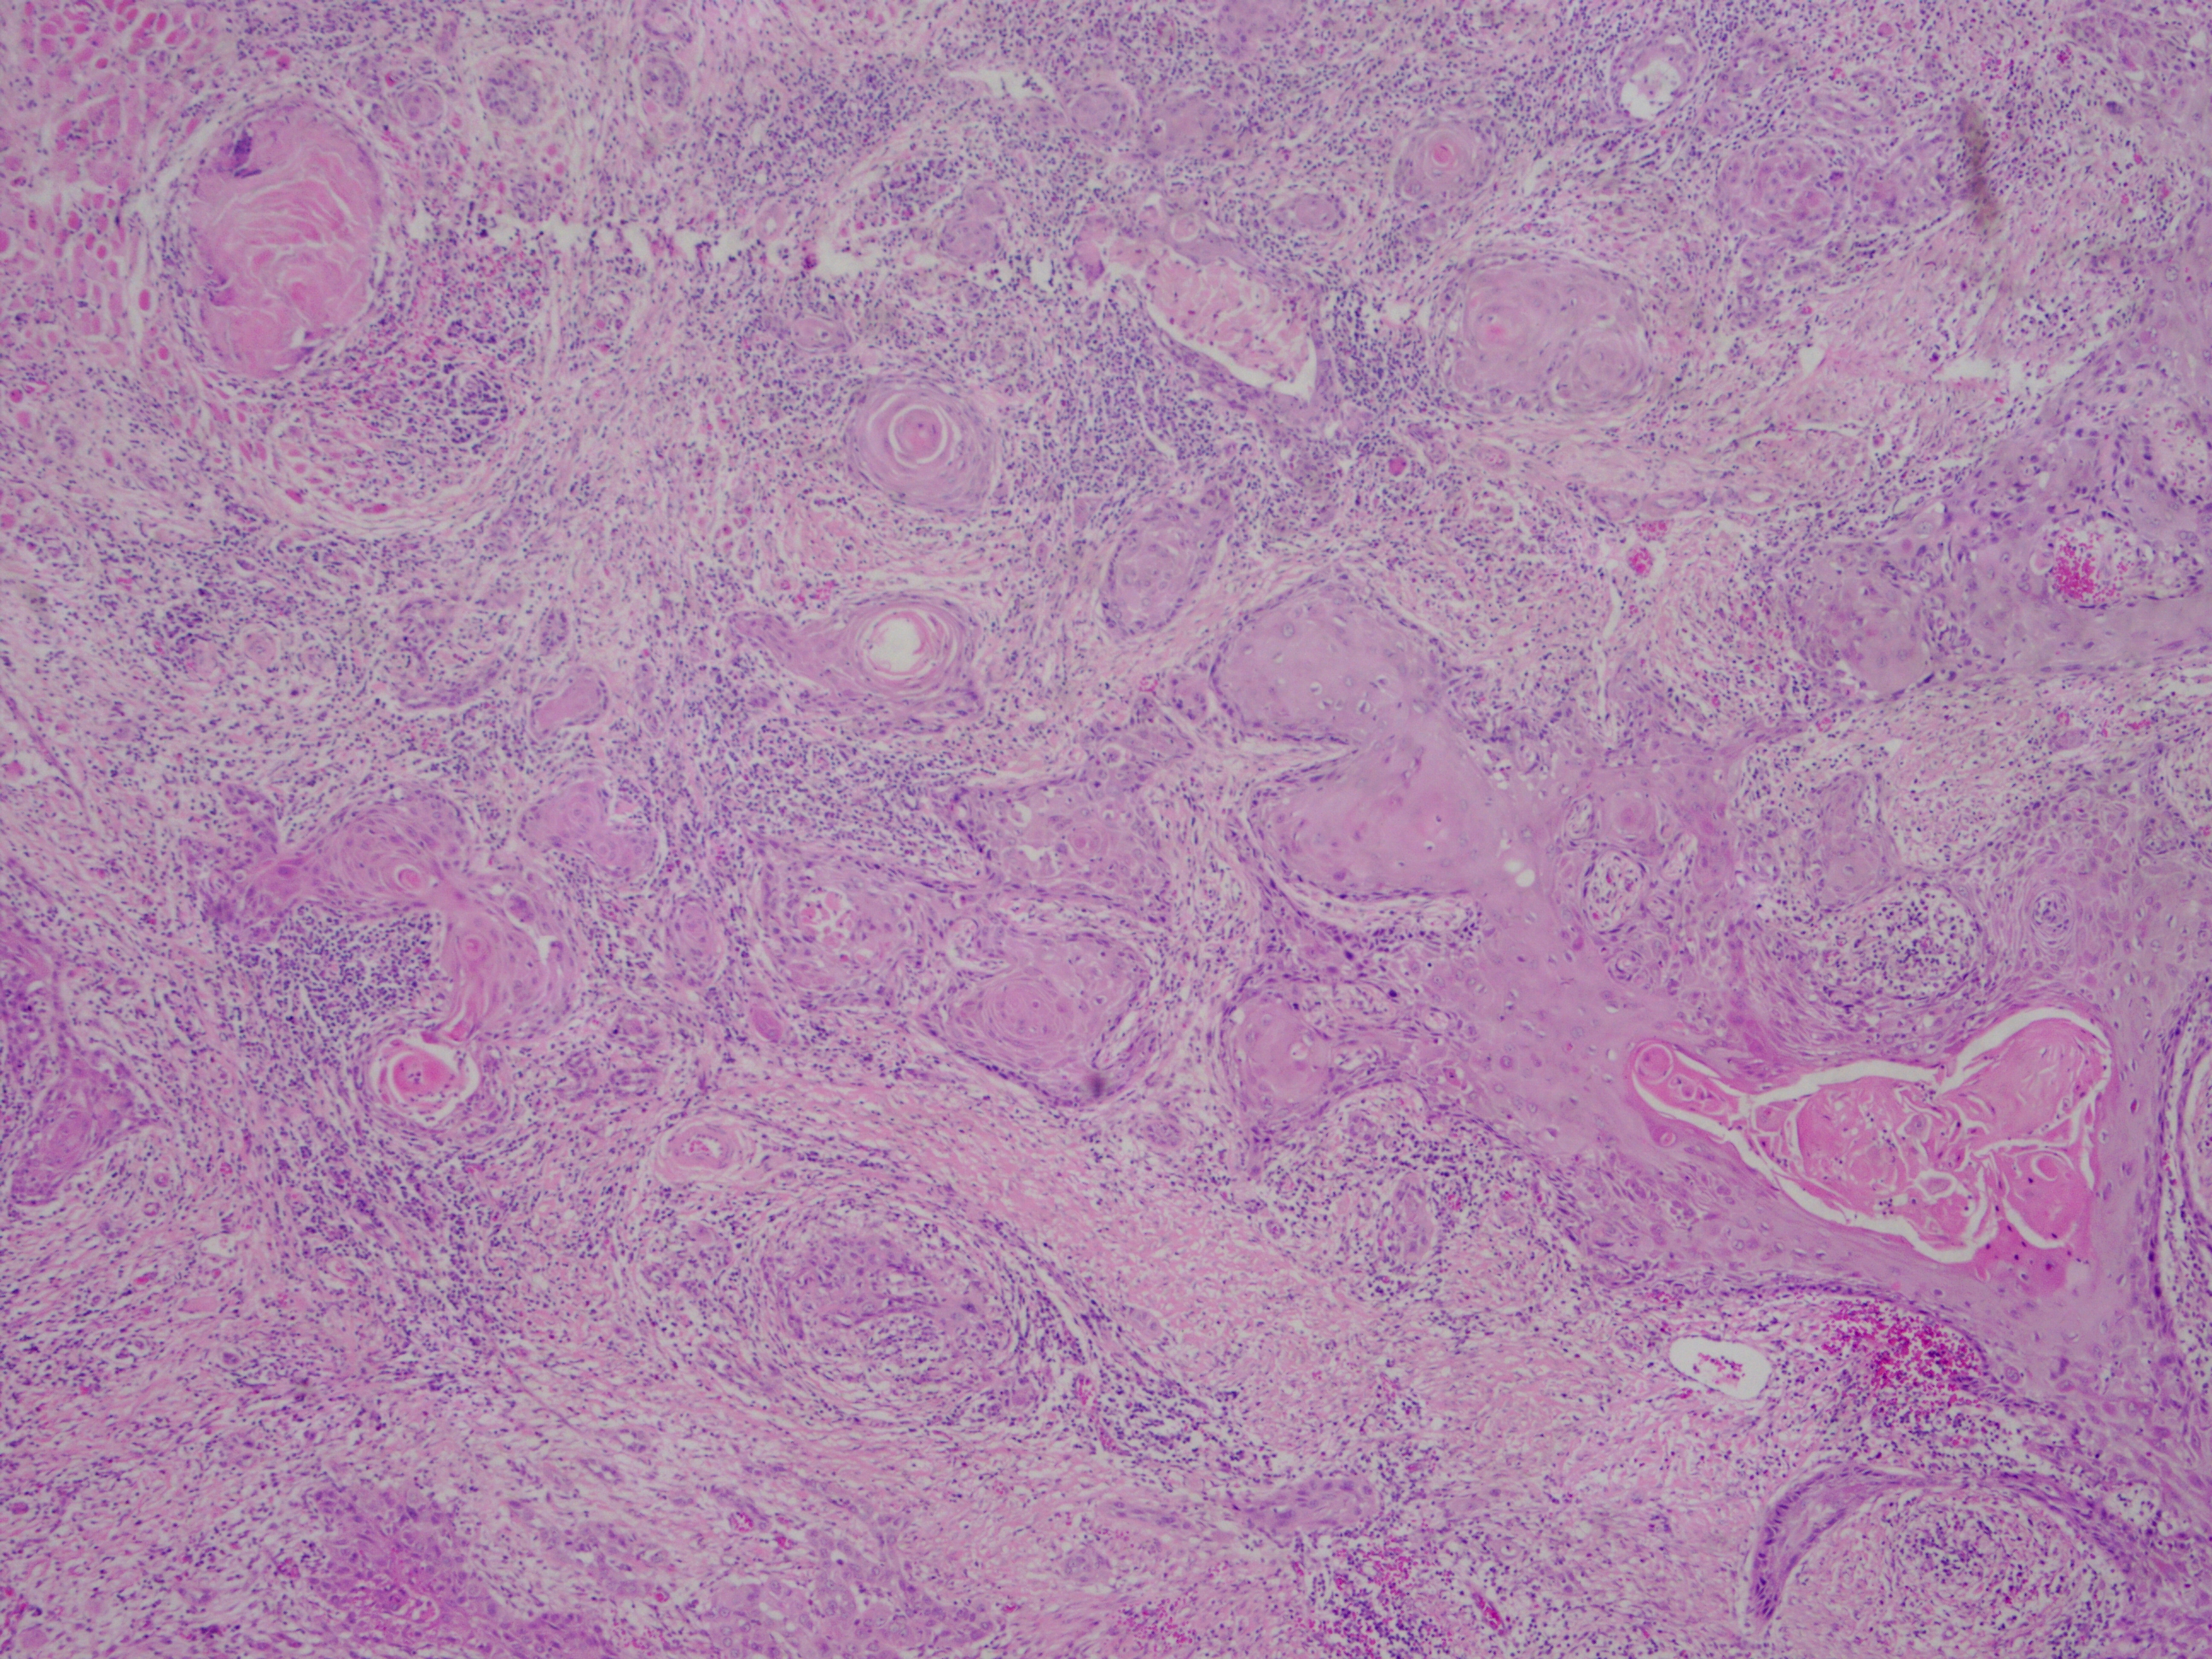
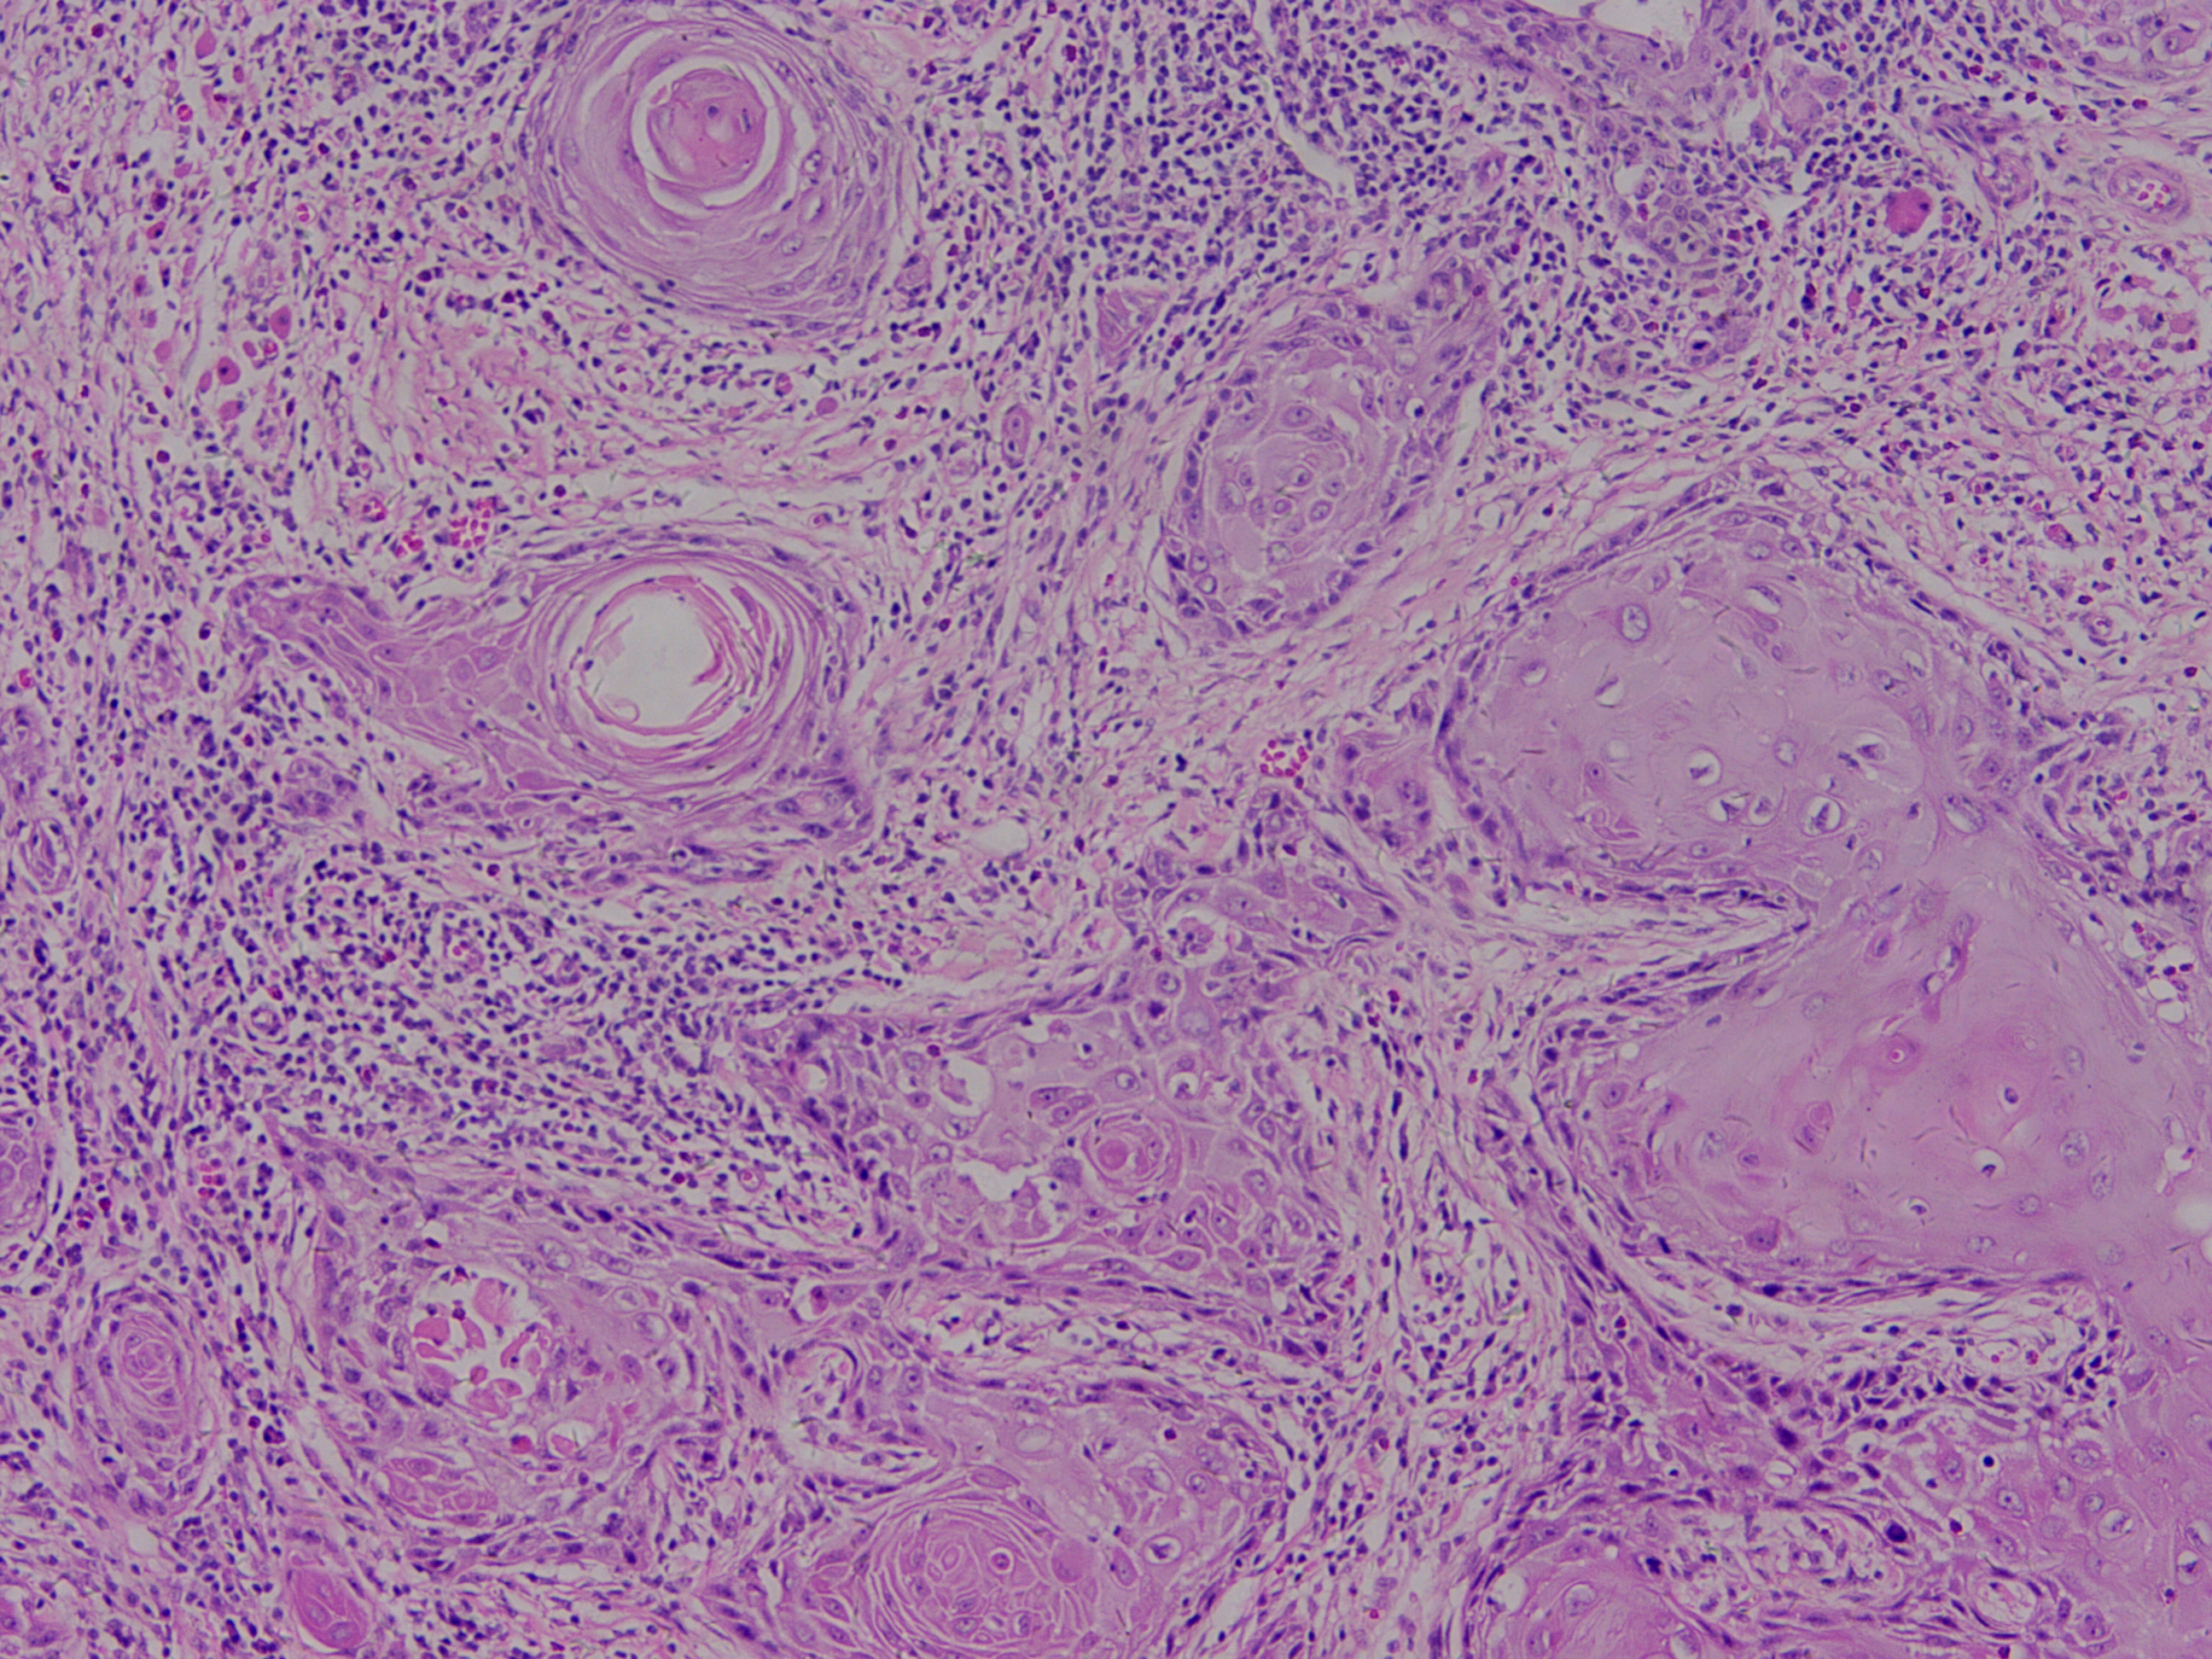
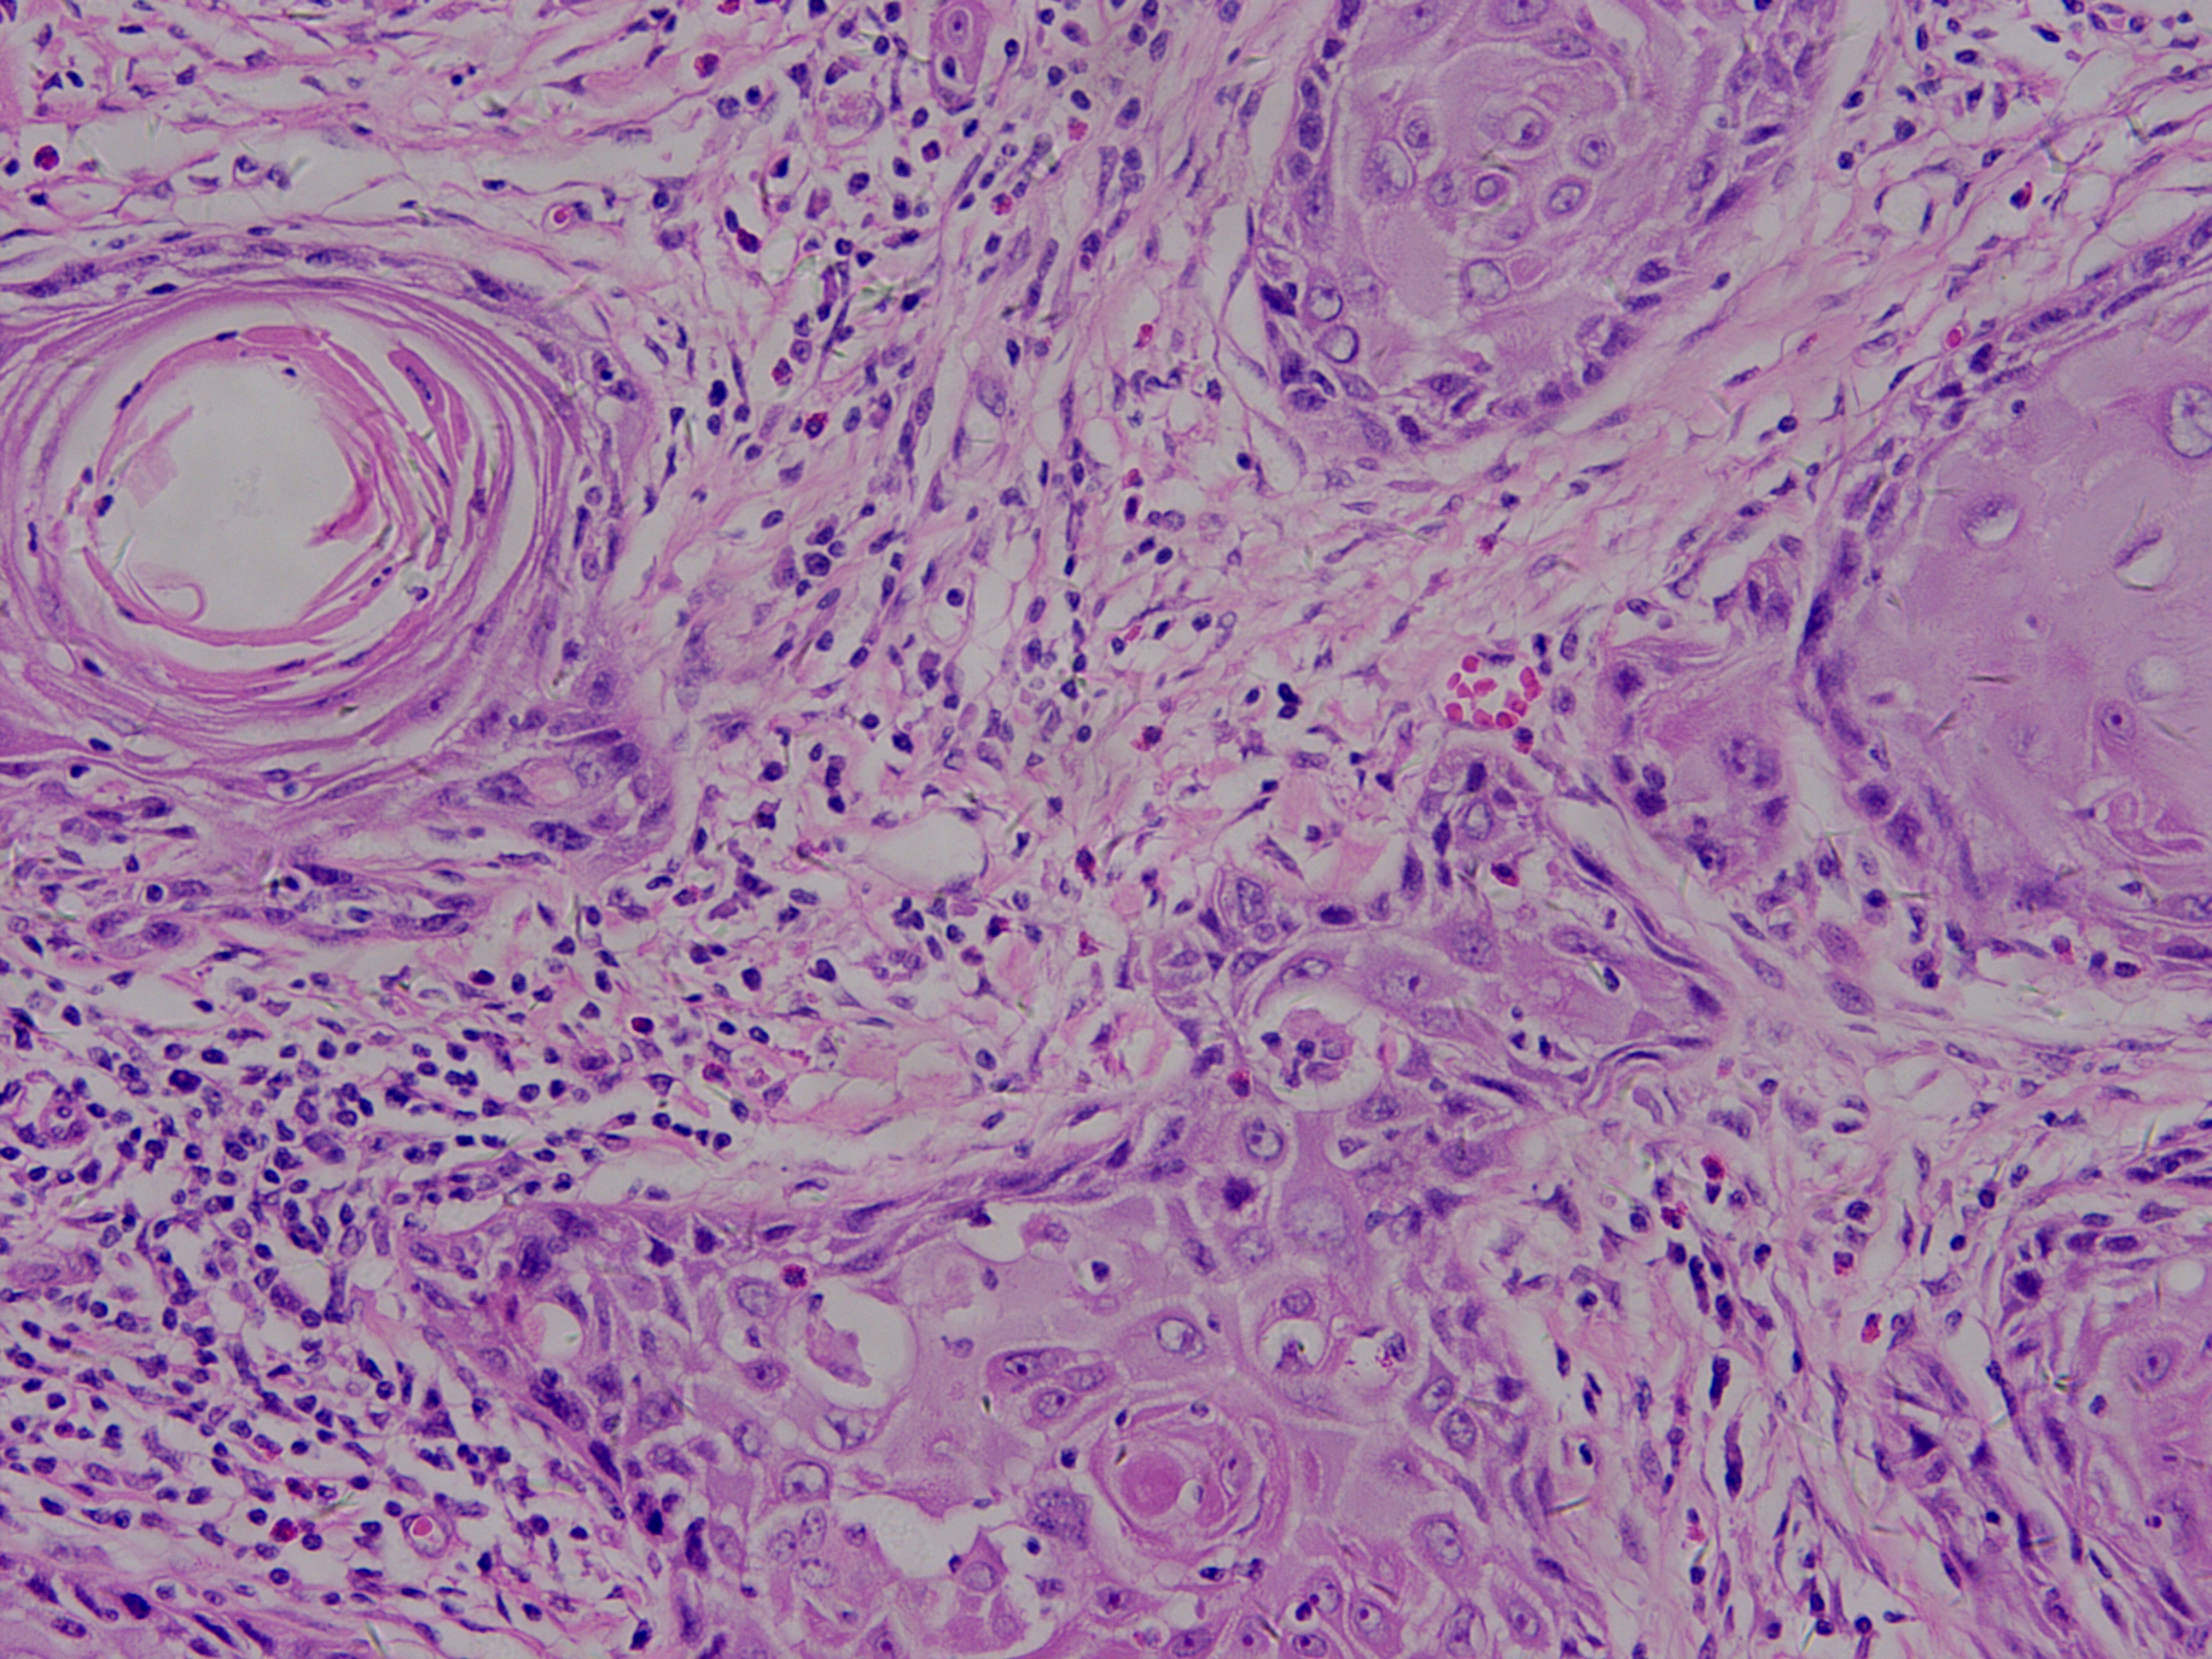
H&E section from the tongue showing the tumor core at total magnifications of 40×, 100× and 200×, in that order.
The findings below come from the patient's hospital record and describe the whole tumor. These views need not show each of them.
{"diagnosis": "oral squamous cell carcinoma", "differentiation": "moderately differentiated", "recorded_in_chart": {"vascular_invasion": false, "perineural_invasion": true, "lymph_node_metastasis": true, "resection_margin": "clear of tumor"}}